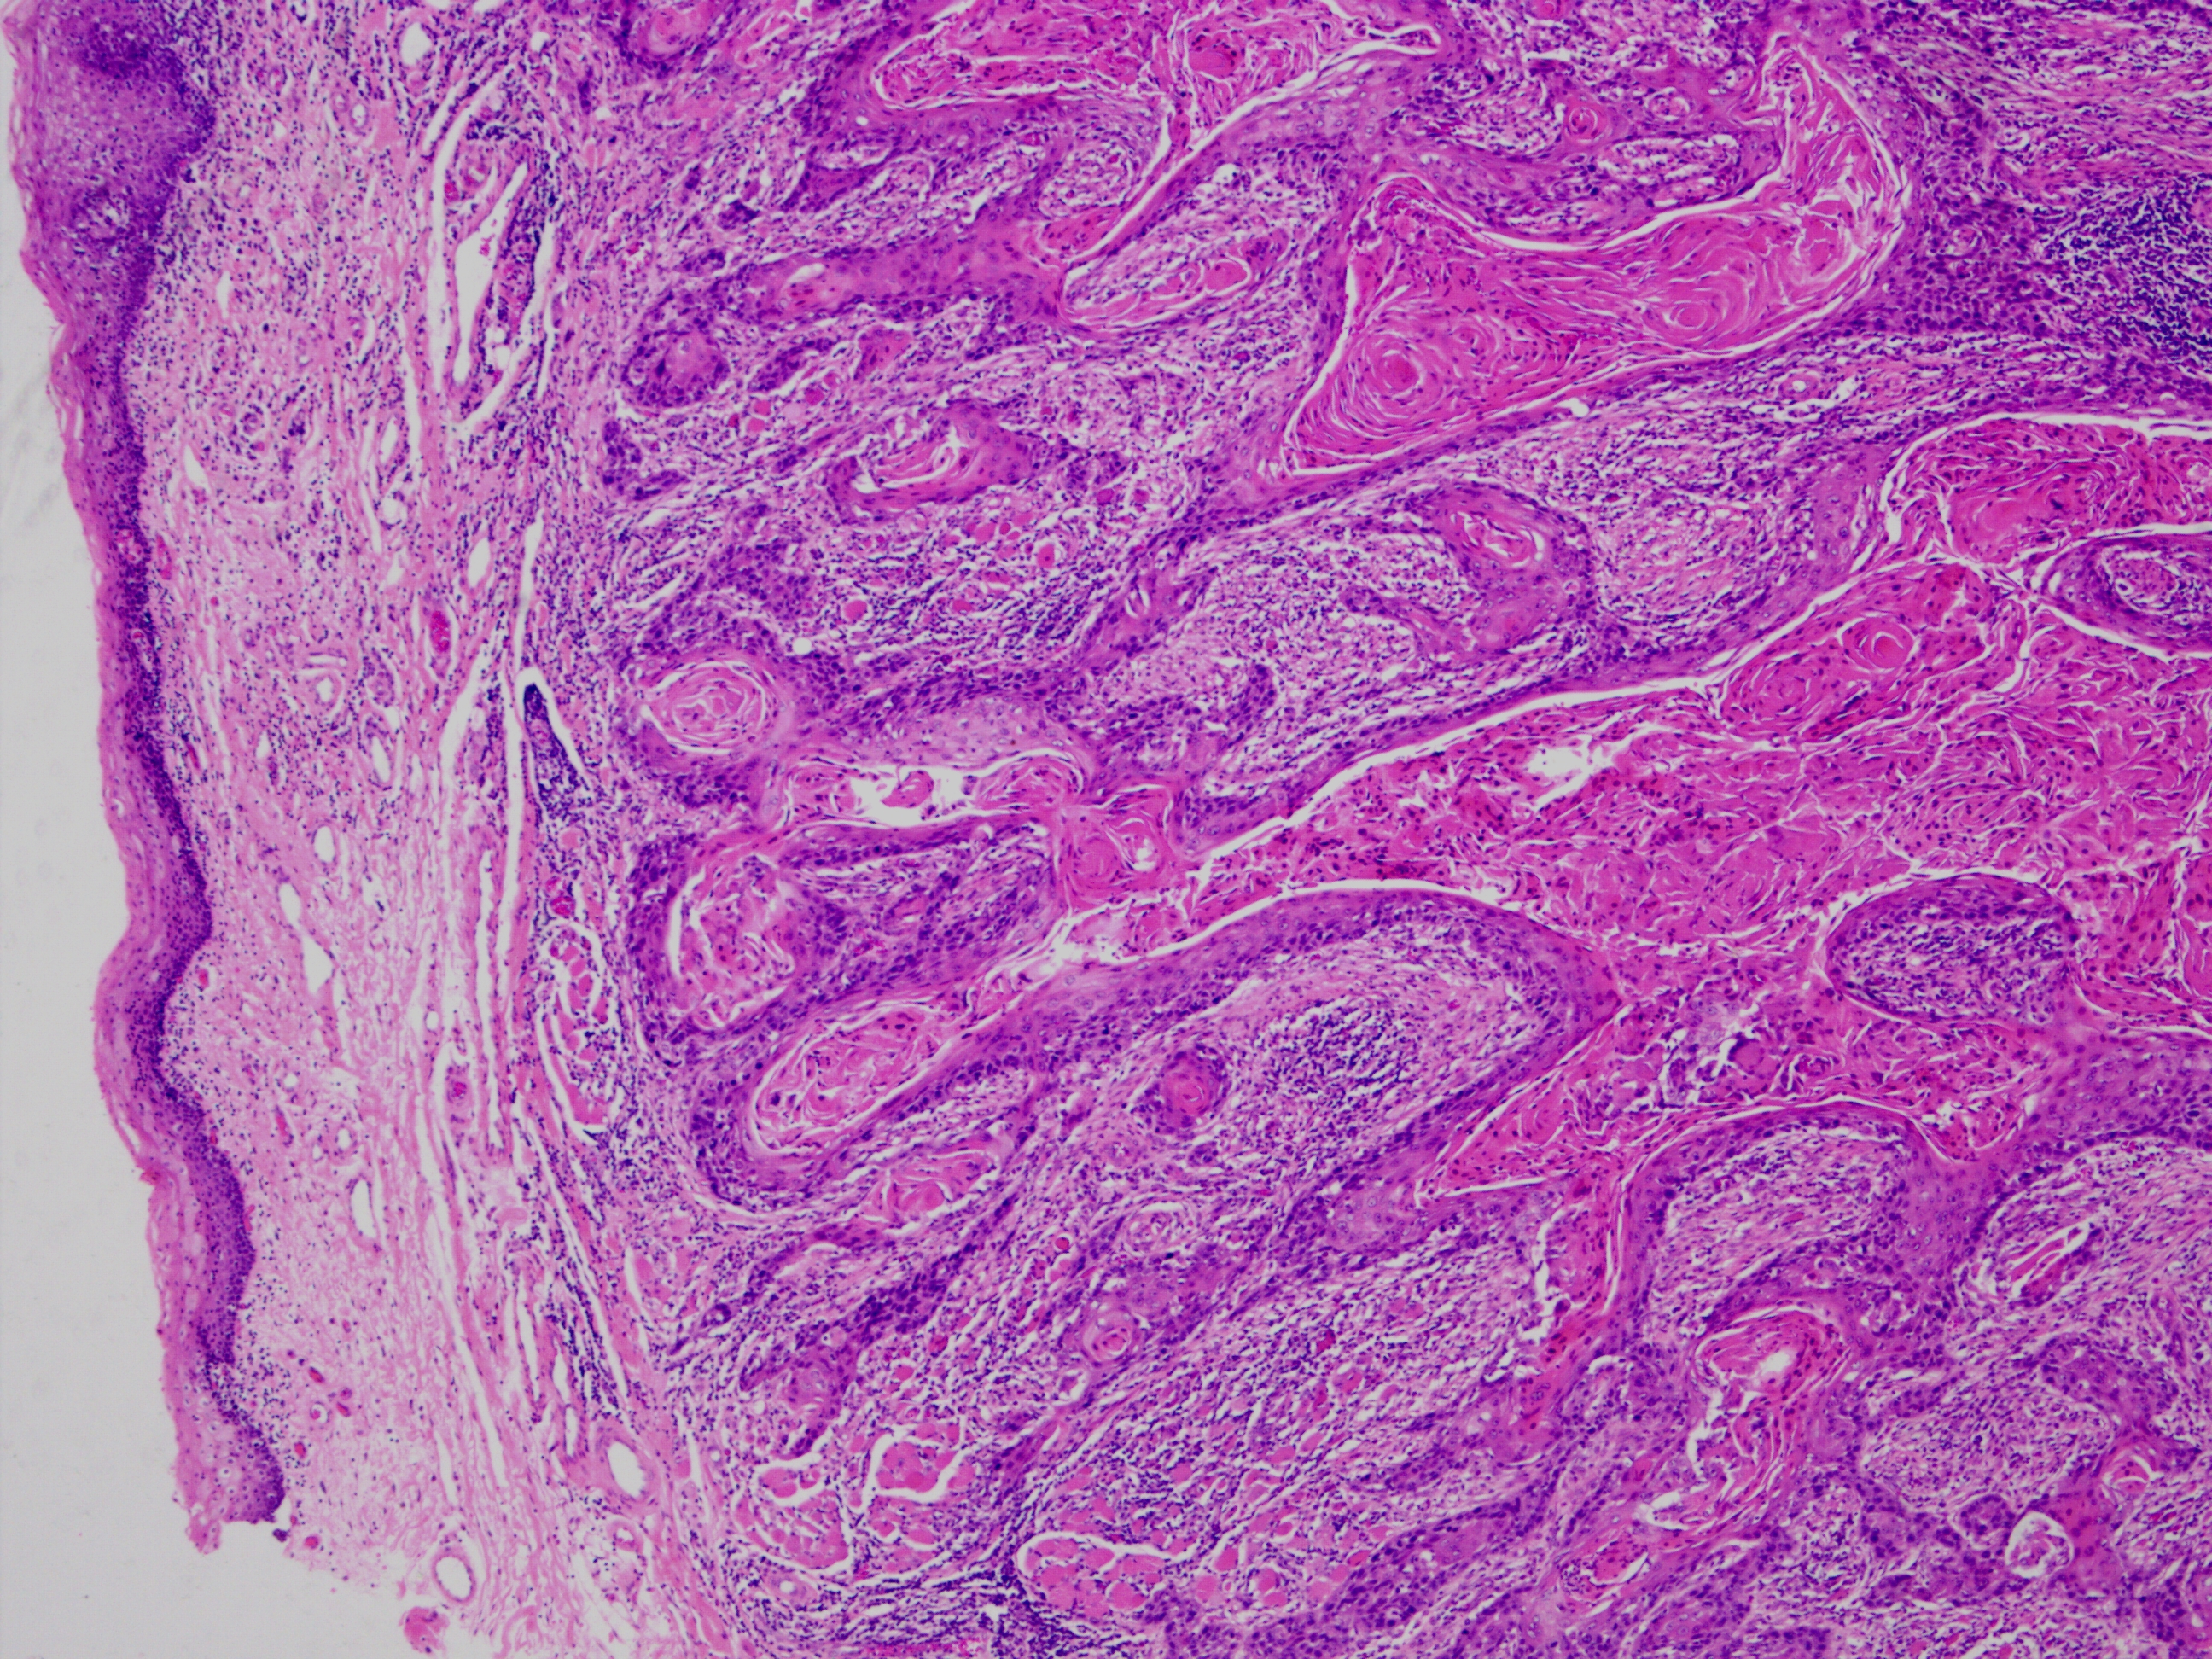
View 1: original magnification ×40.
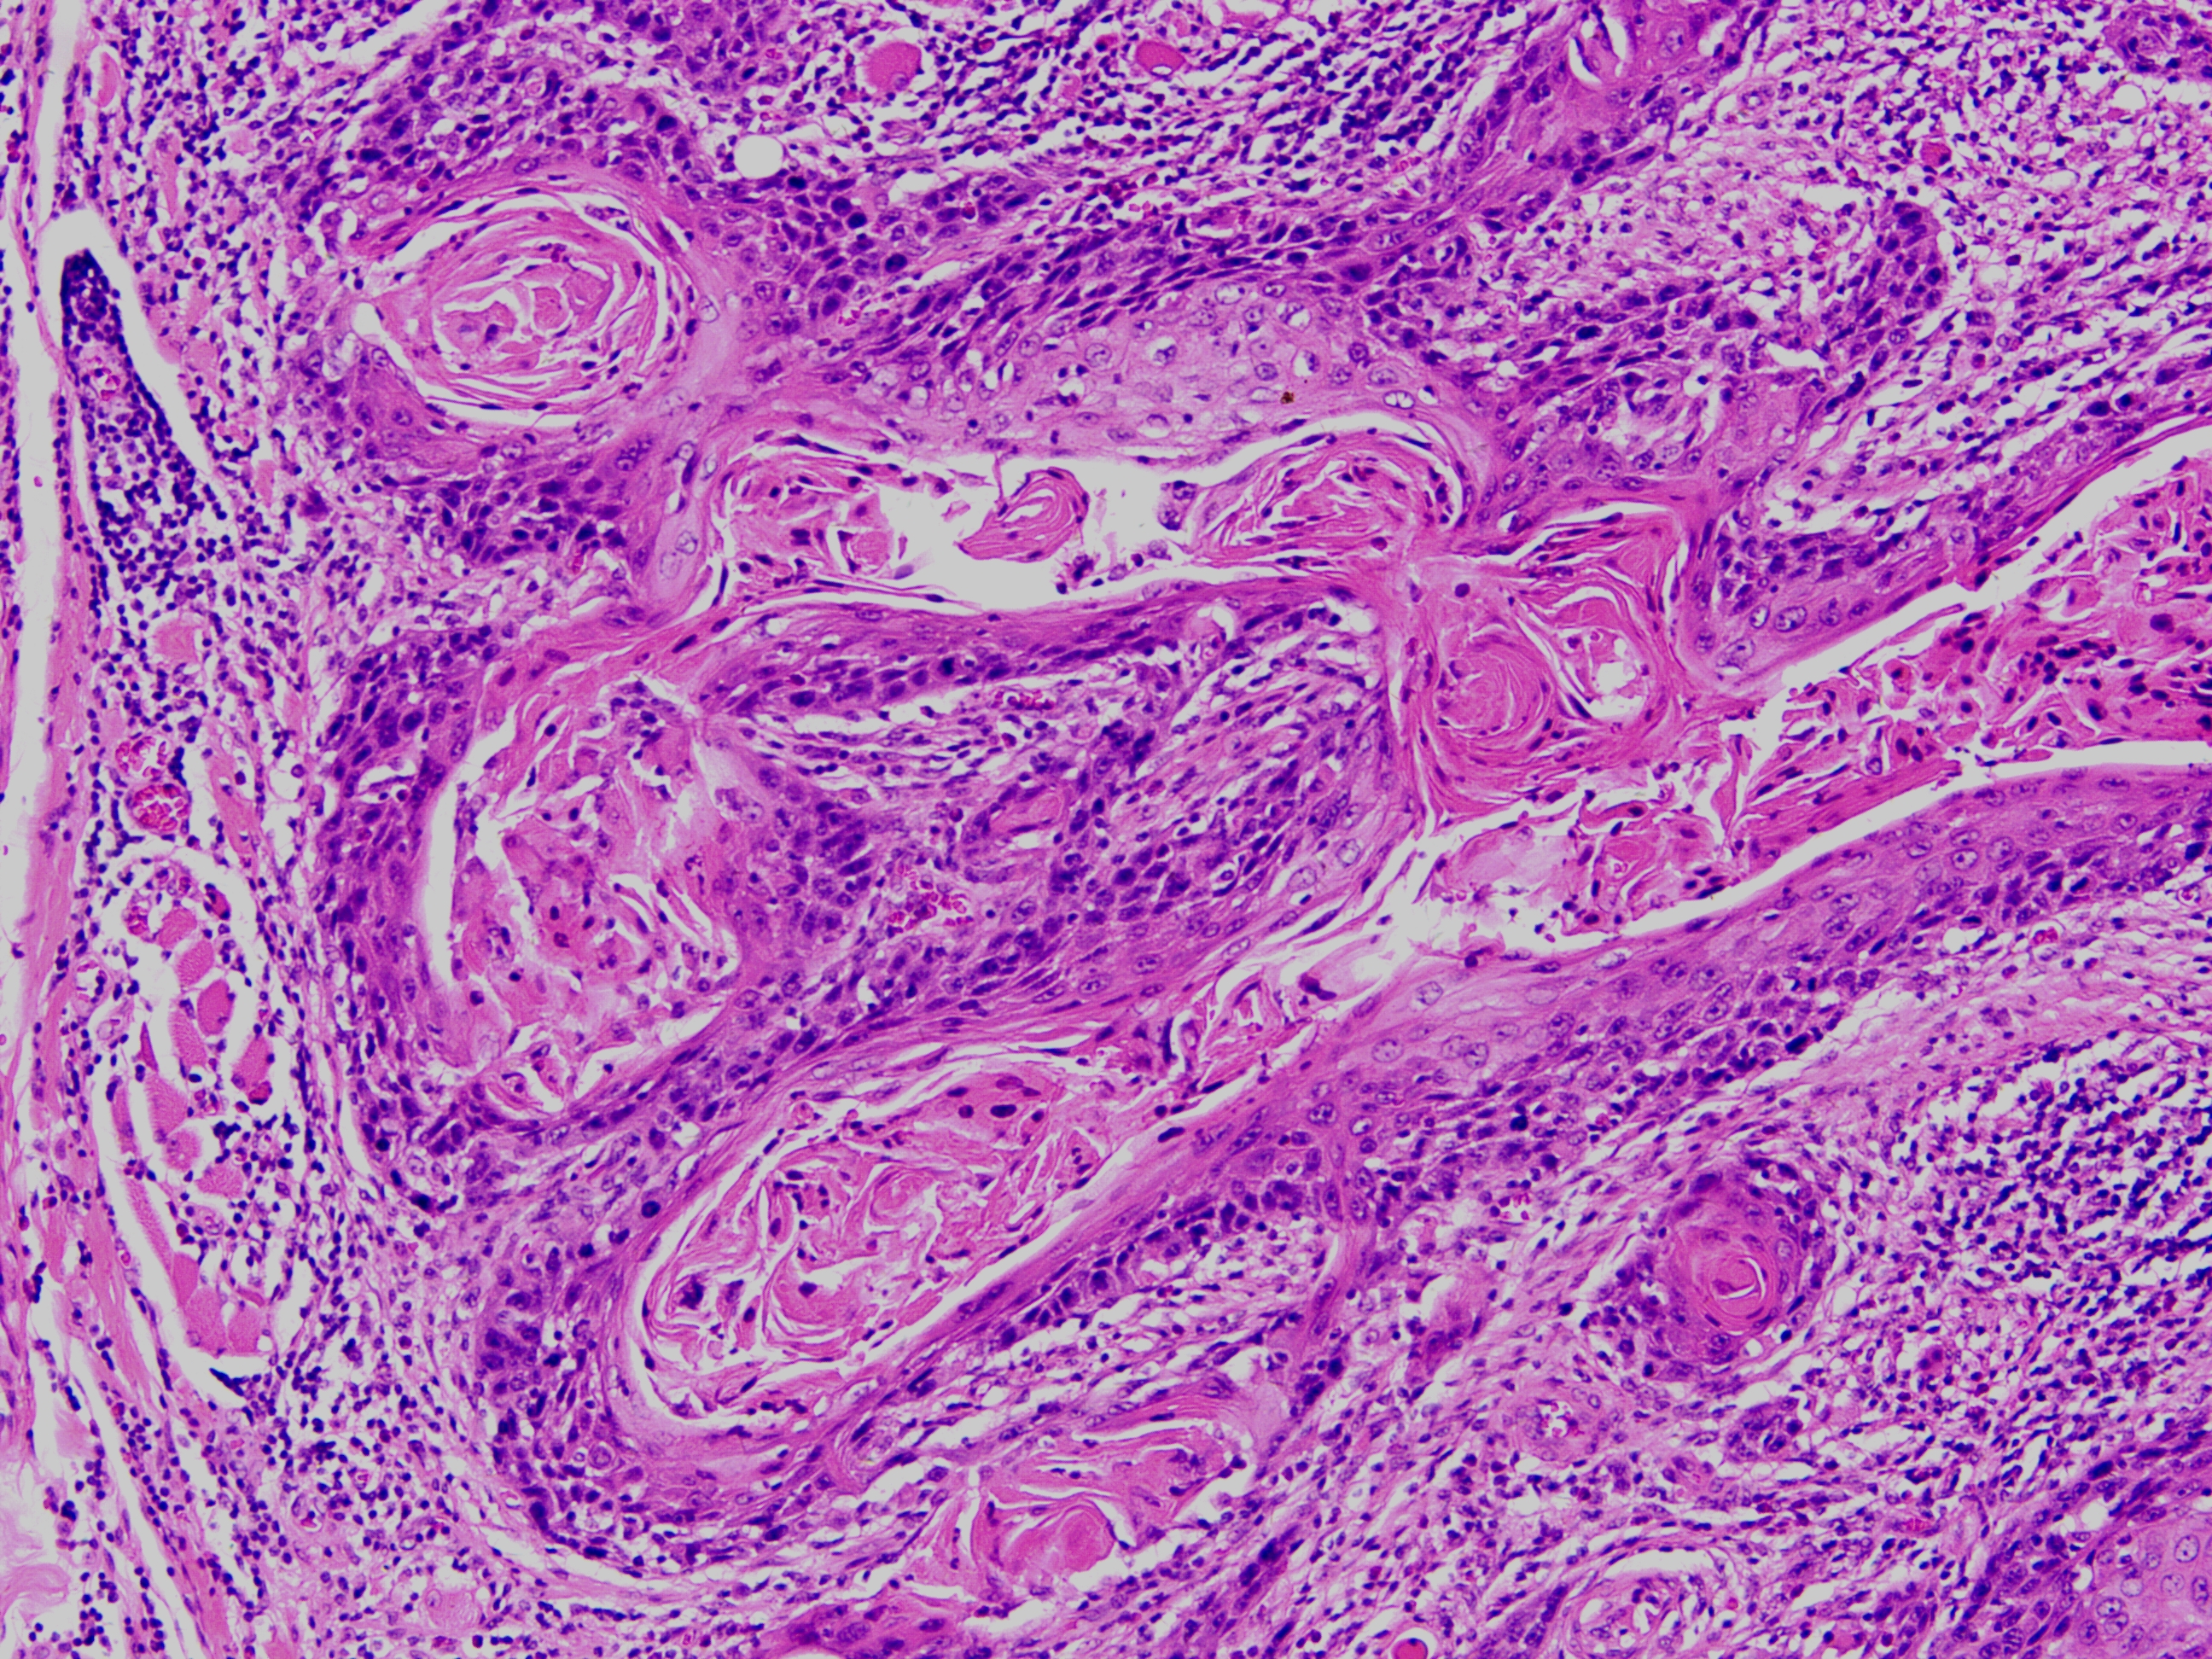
View 2: original magnification ×100.
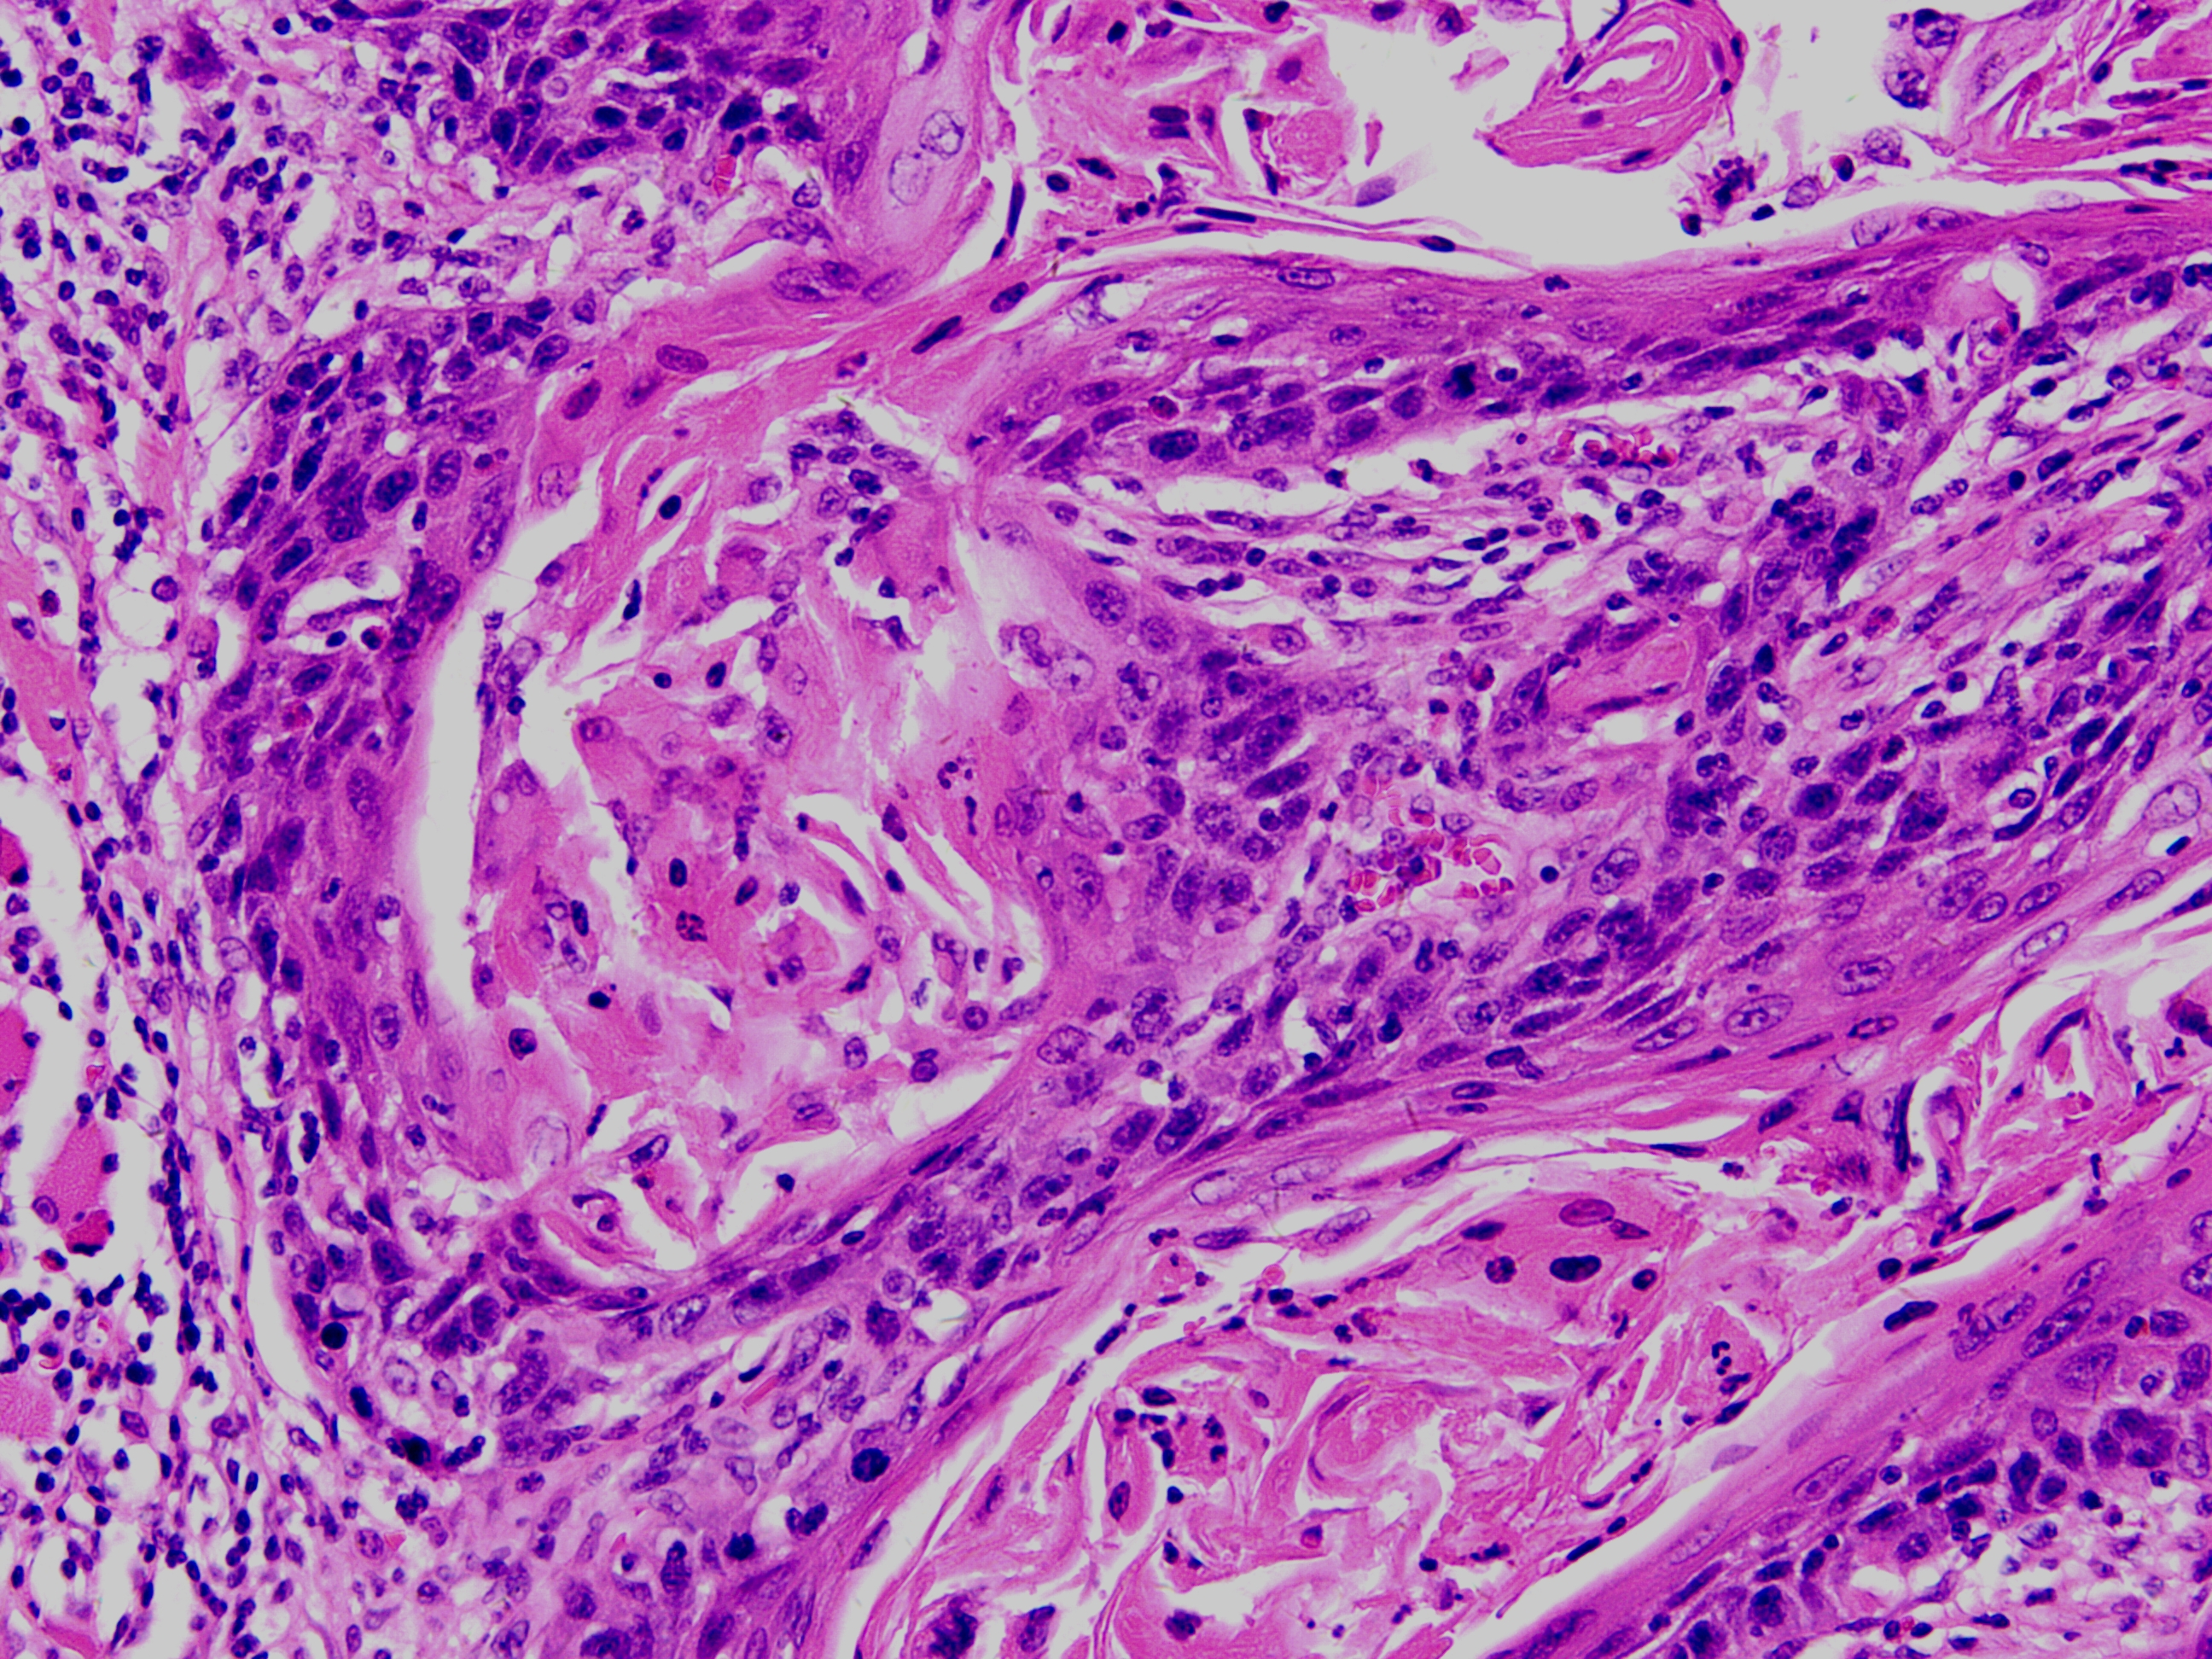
View 3: original magnification ×200.
Histology of a lesion of the tongue (H&E). The pathologist photographed the tumor.
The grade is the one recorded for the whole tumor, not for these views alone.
{"diagnosis": "squamous cell carcinoma", "differentiation": "moderately differentiated"}